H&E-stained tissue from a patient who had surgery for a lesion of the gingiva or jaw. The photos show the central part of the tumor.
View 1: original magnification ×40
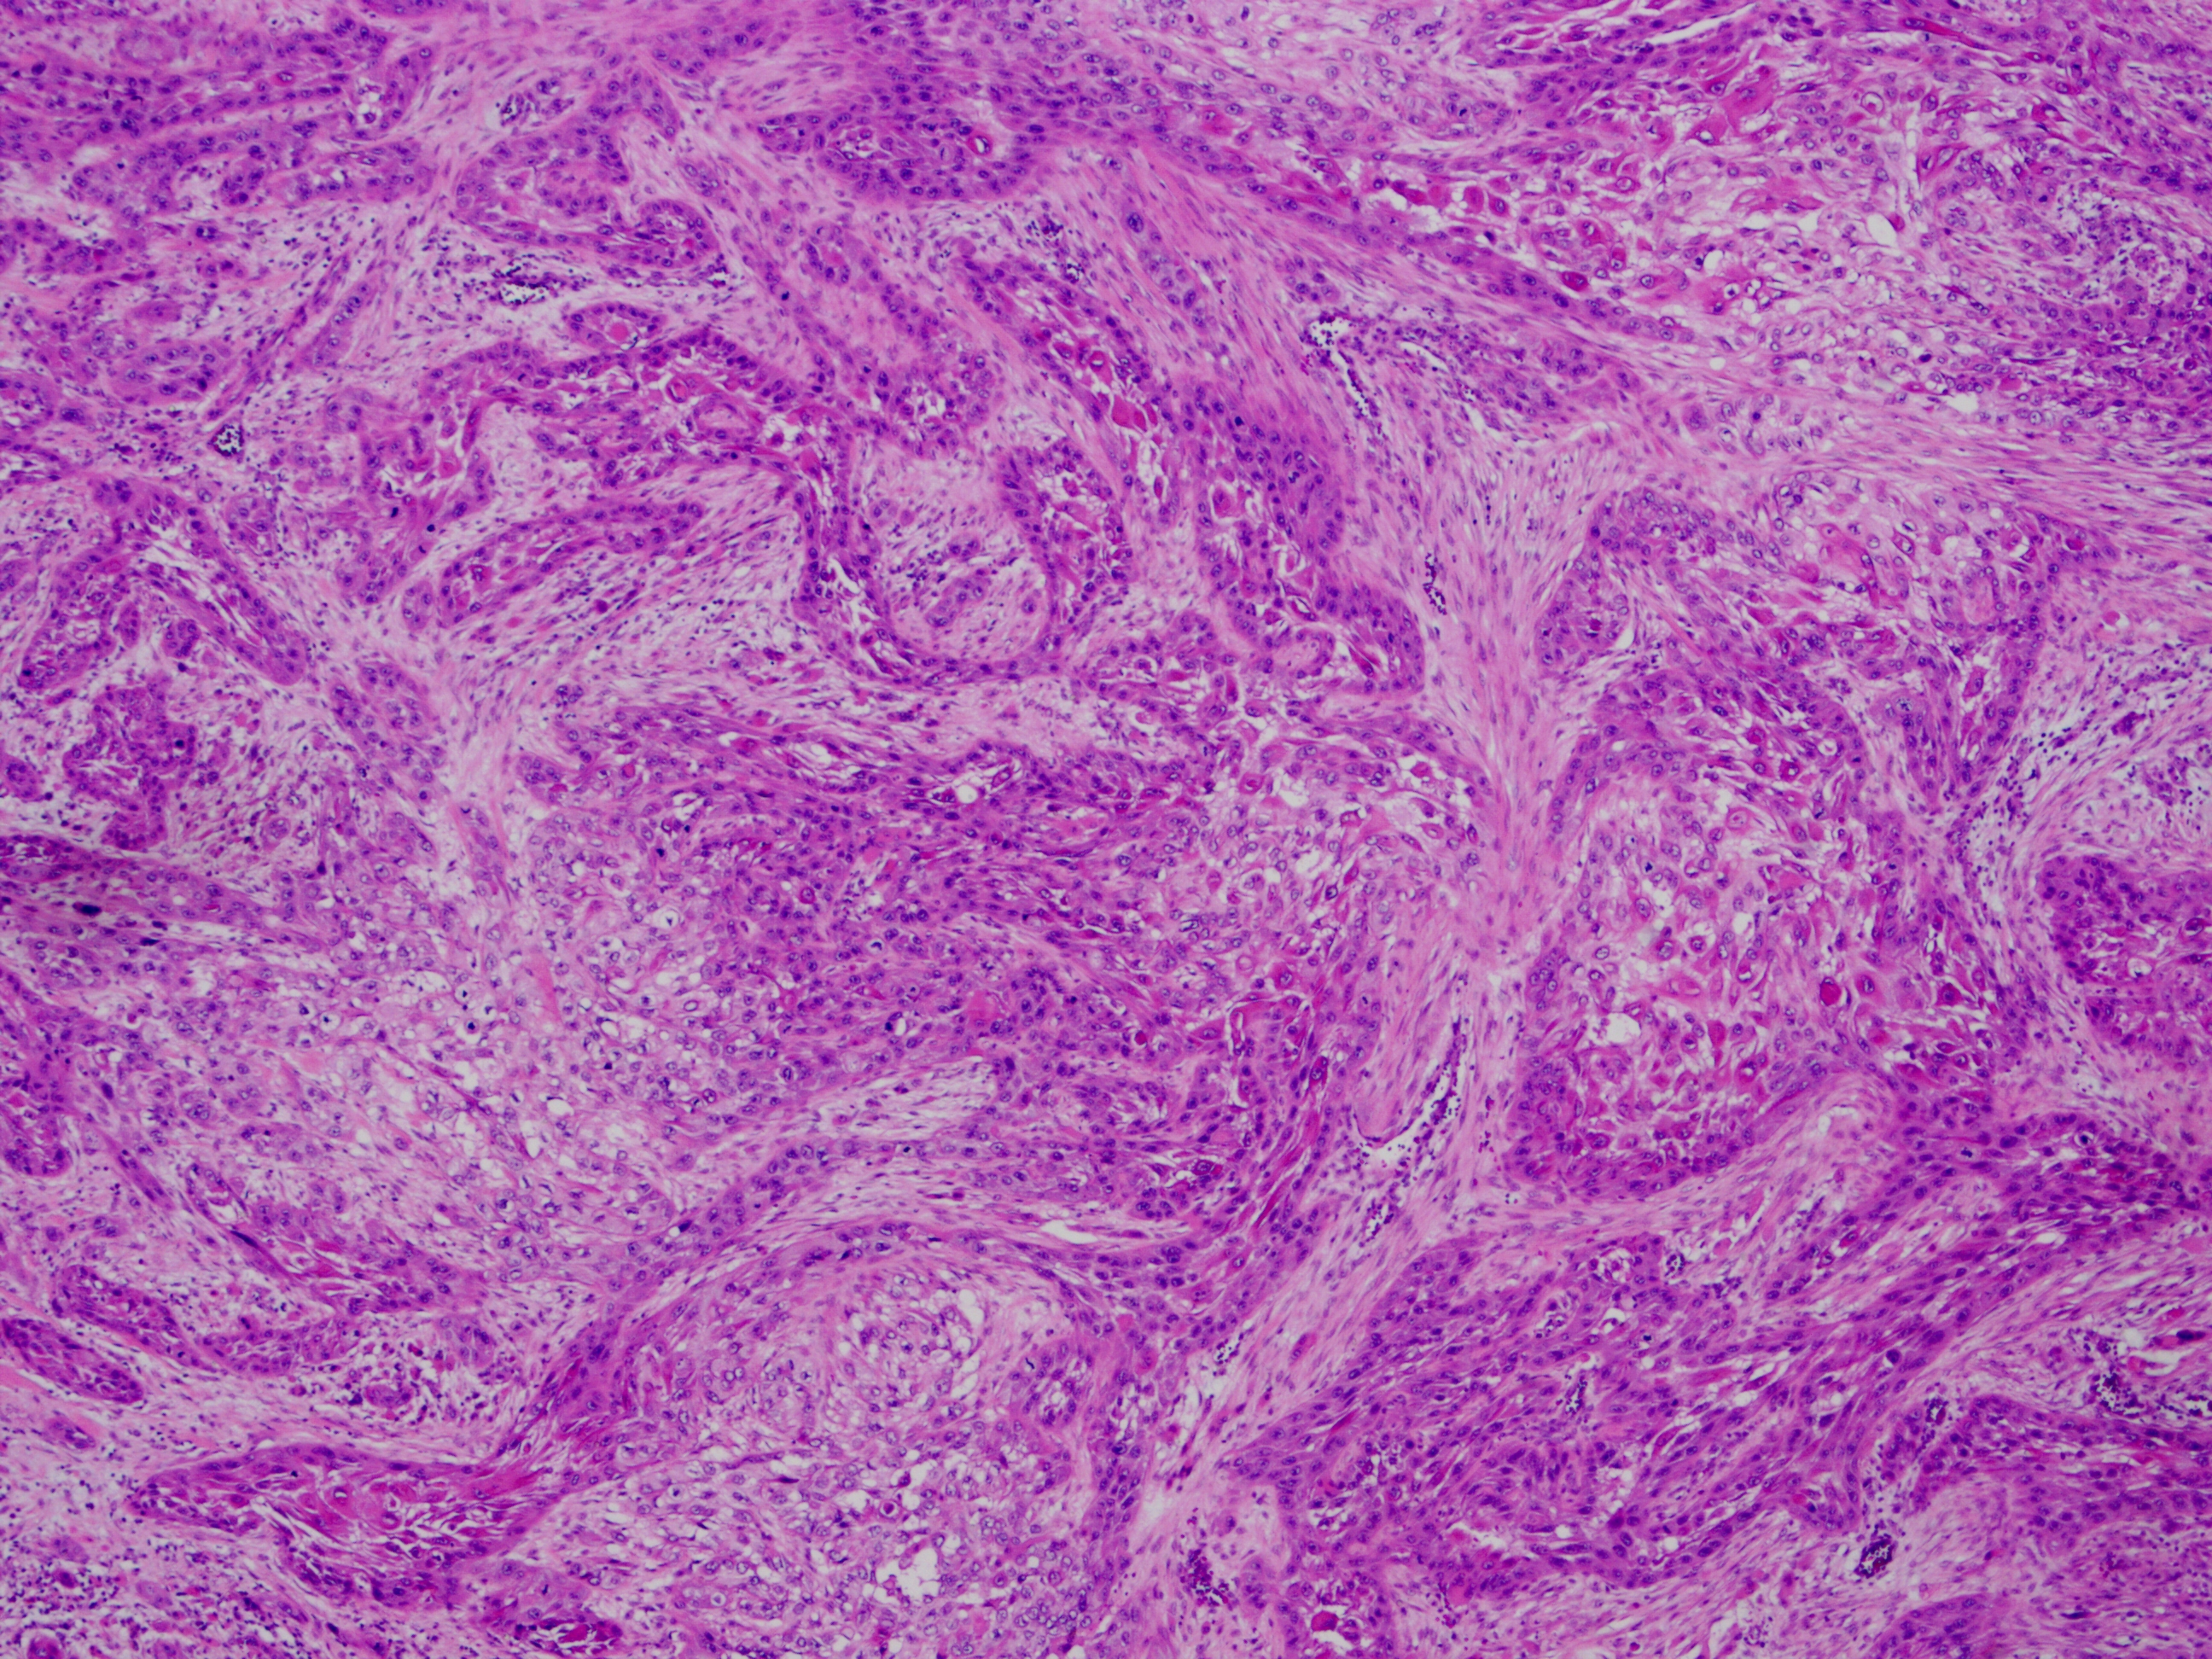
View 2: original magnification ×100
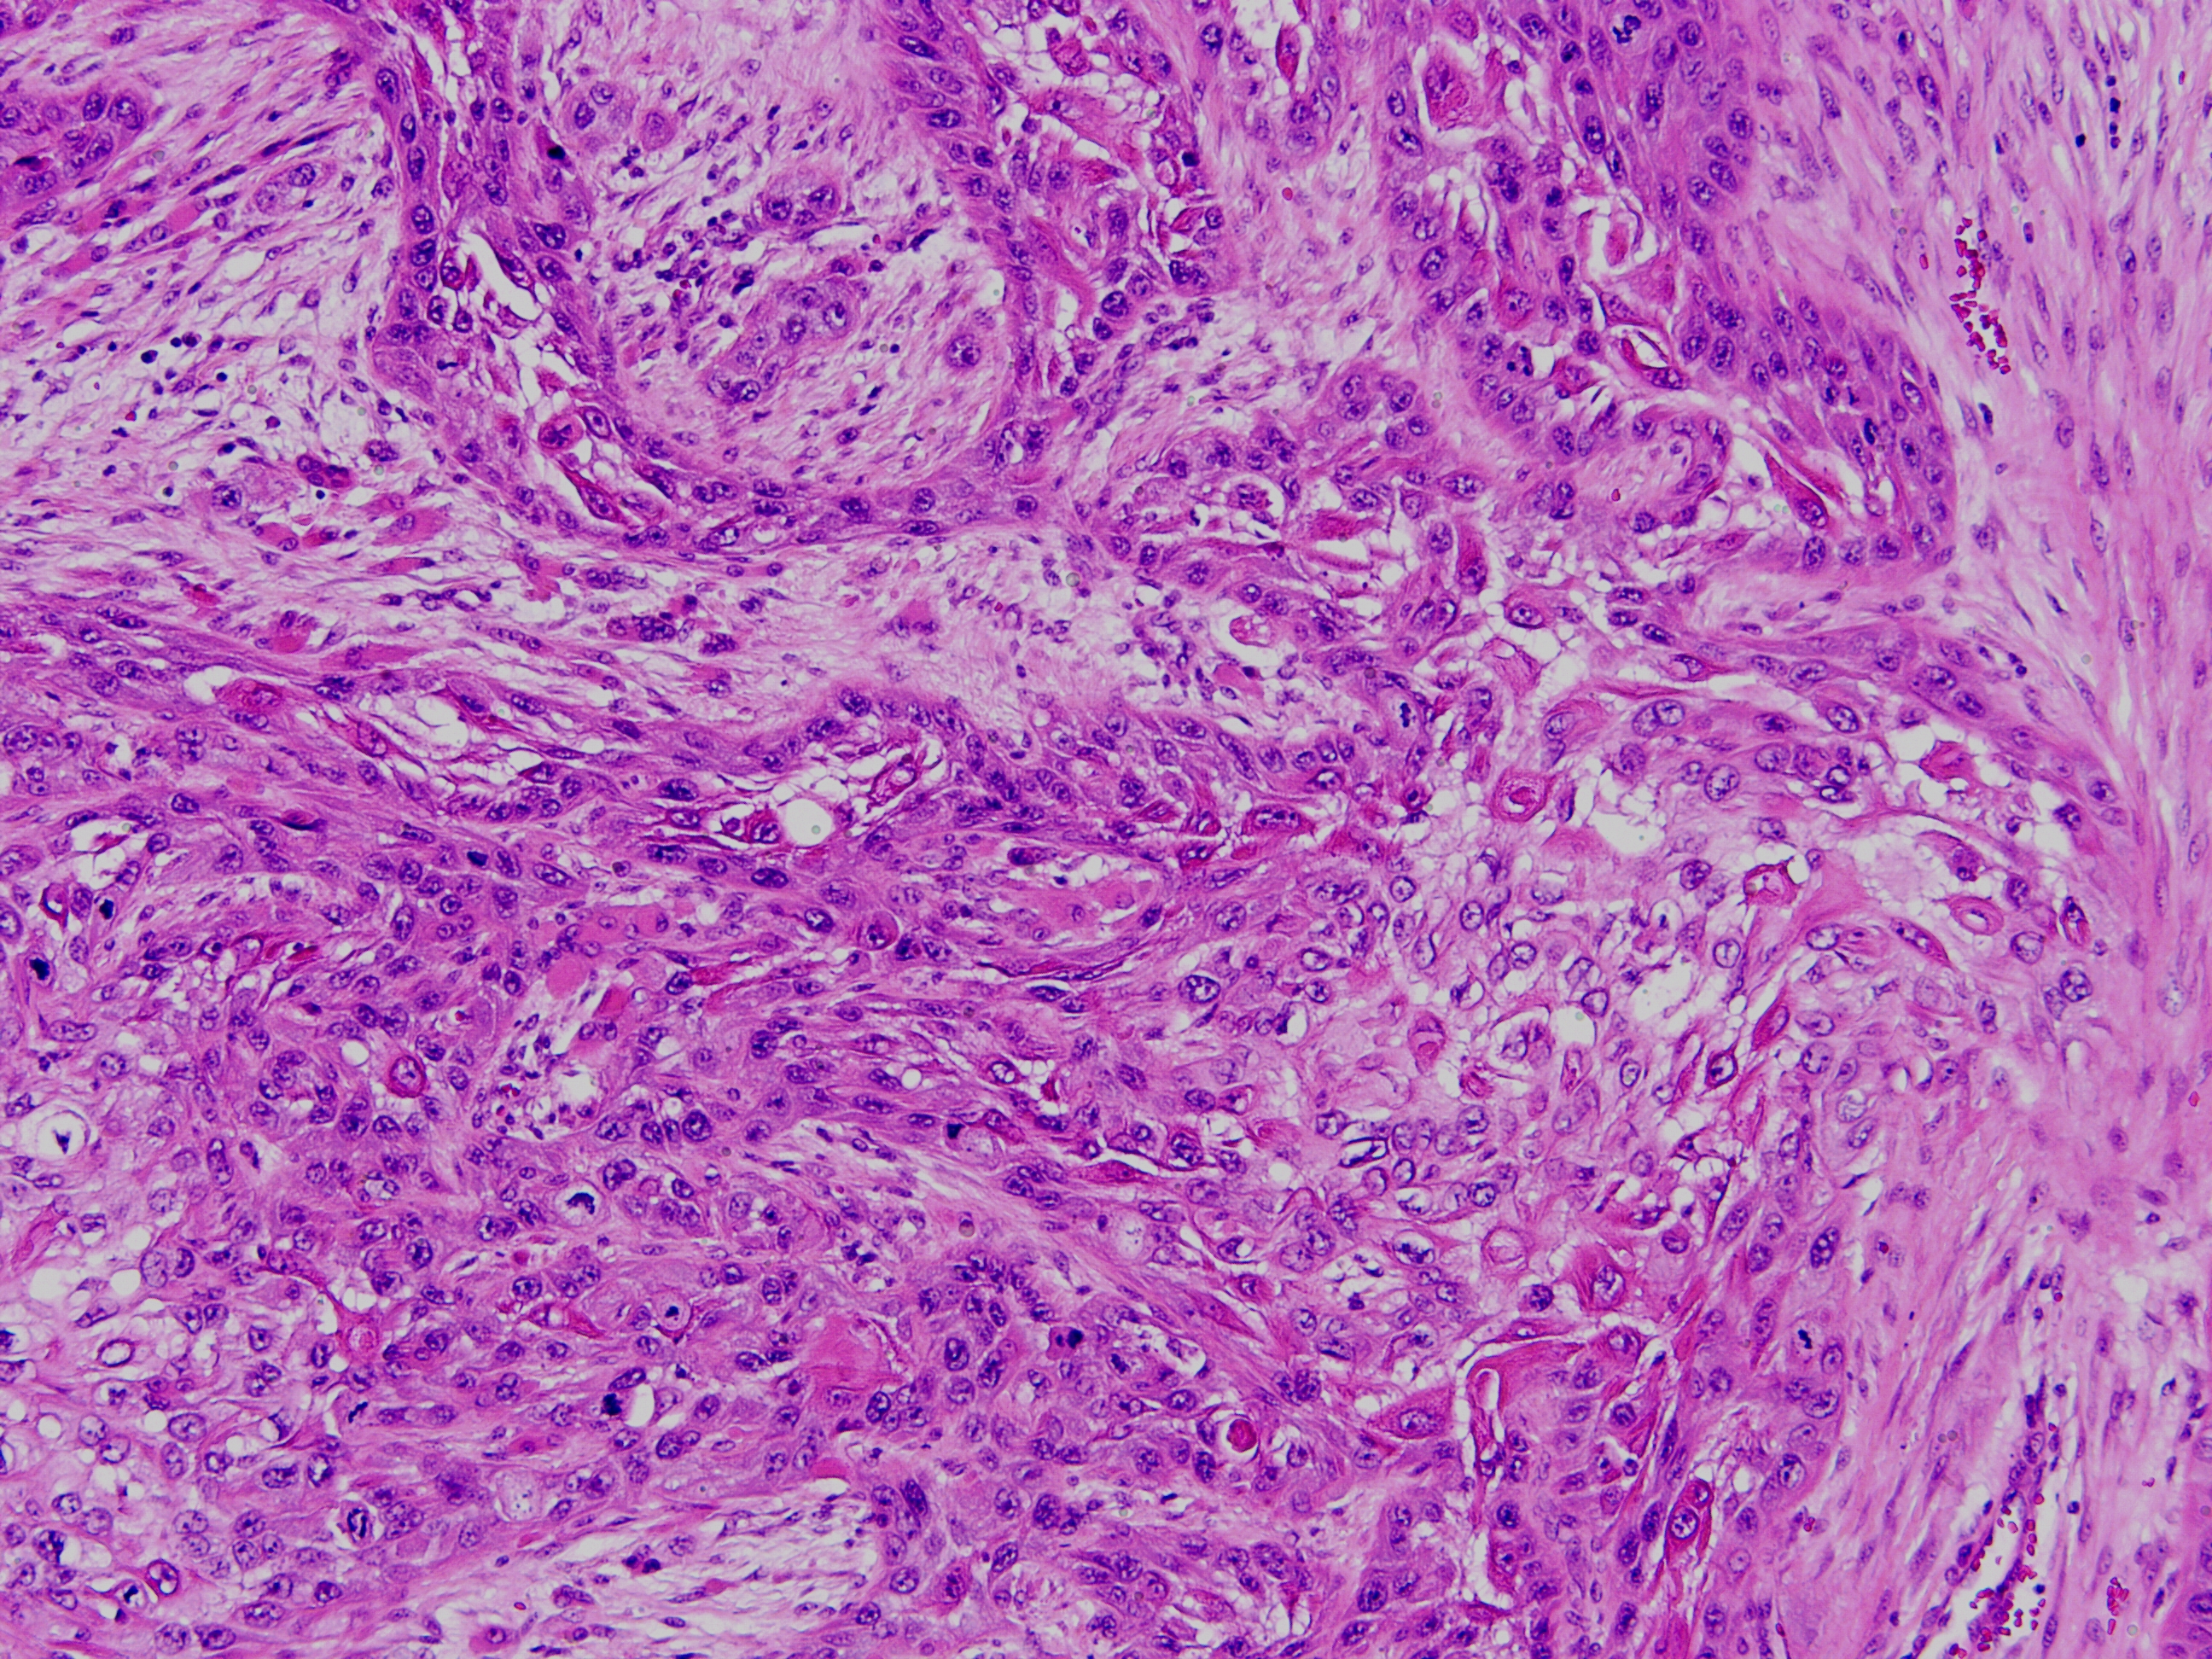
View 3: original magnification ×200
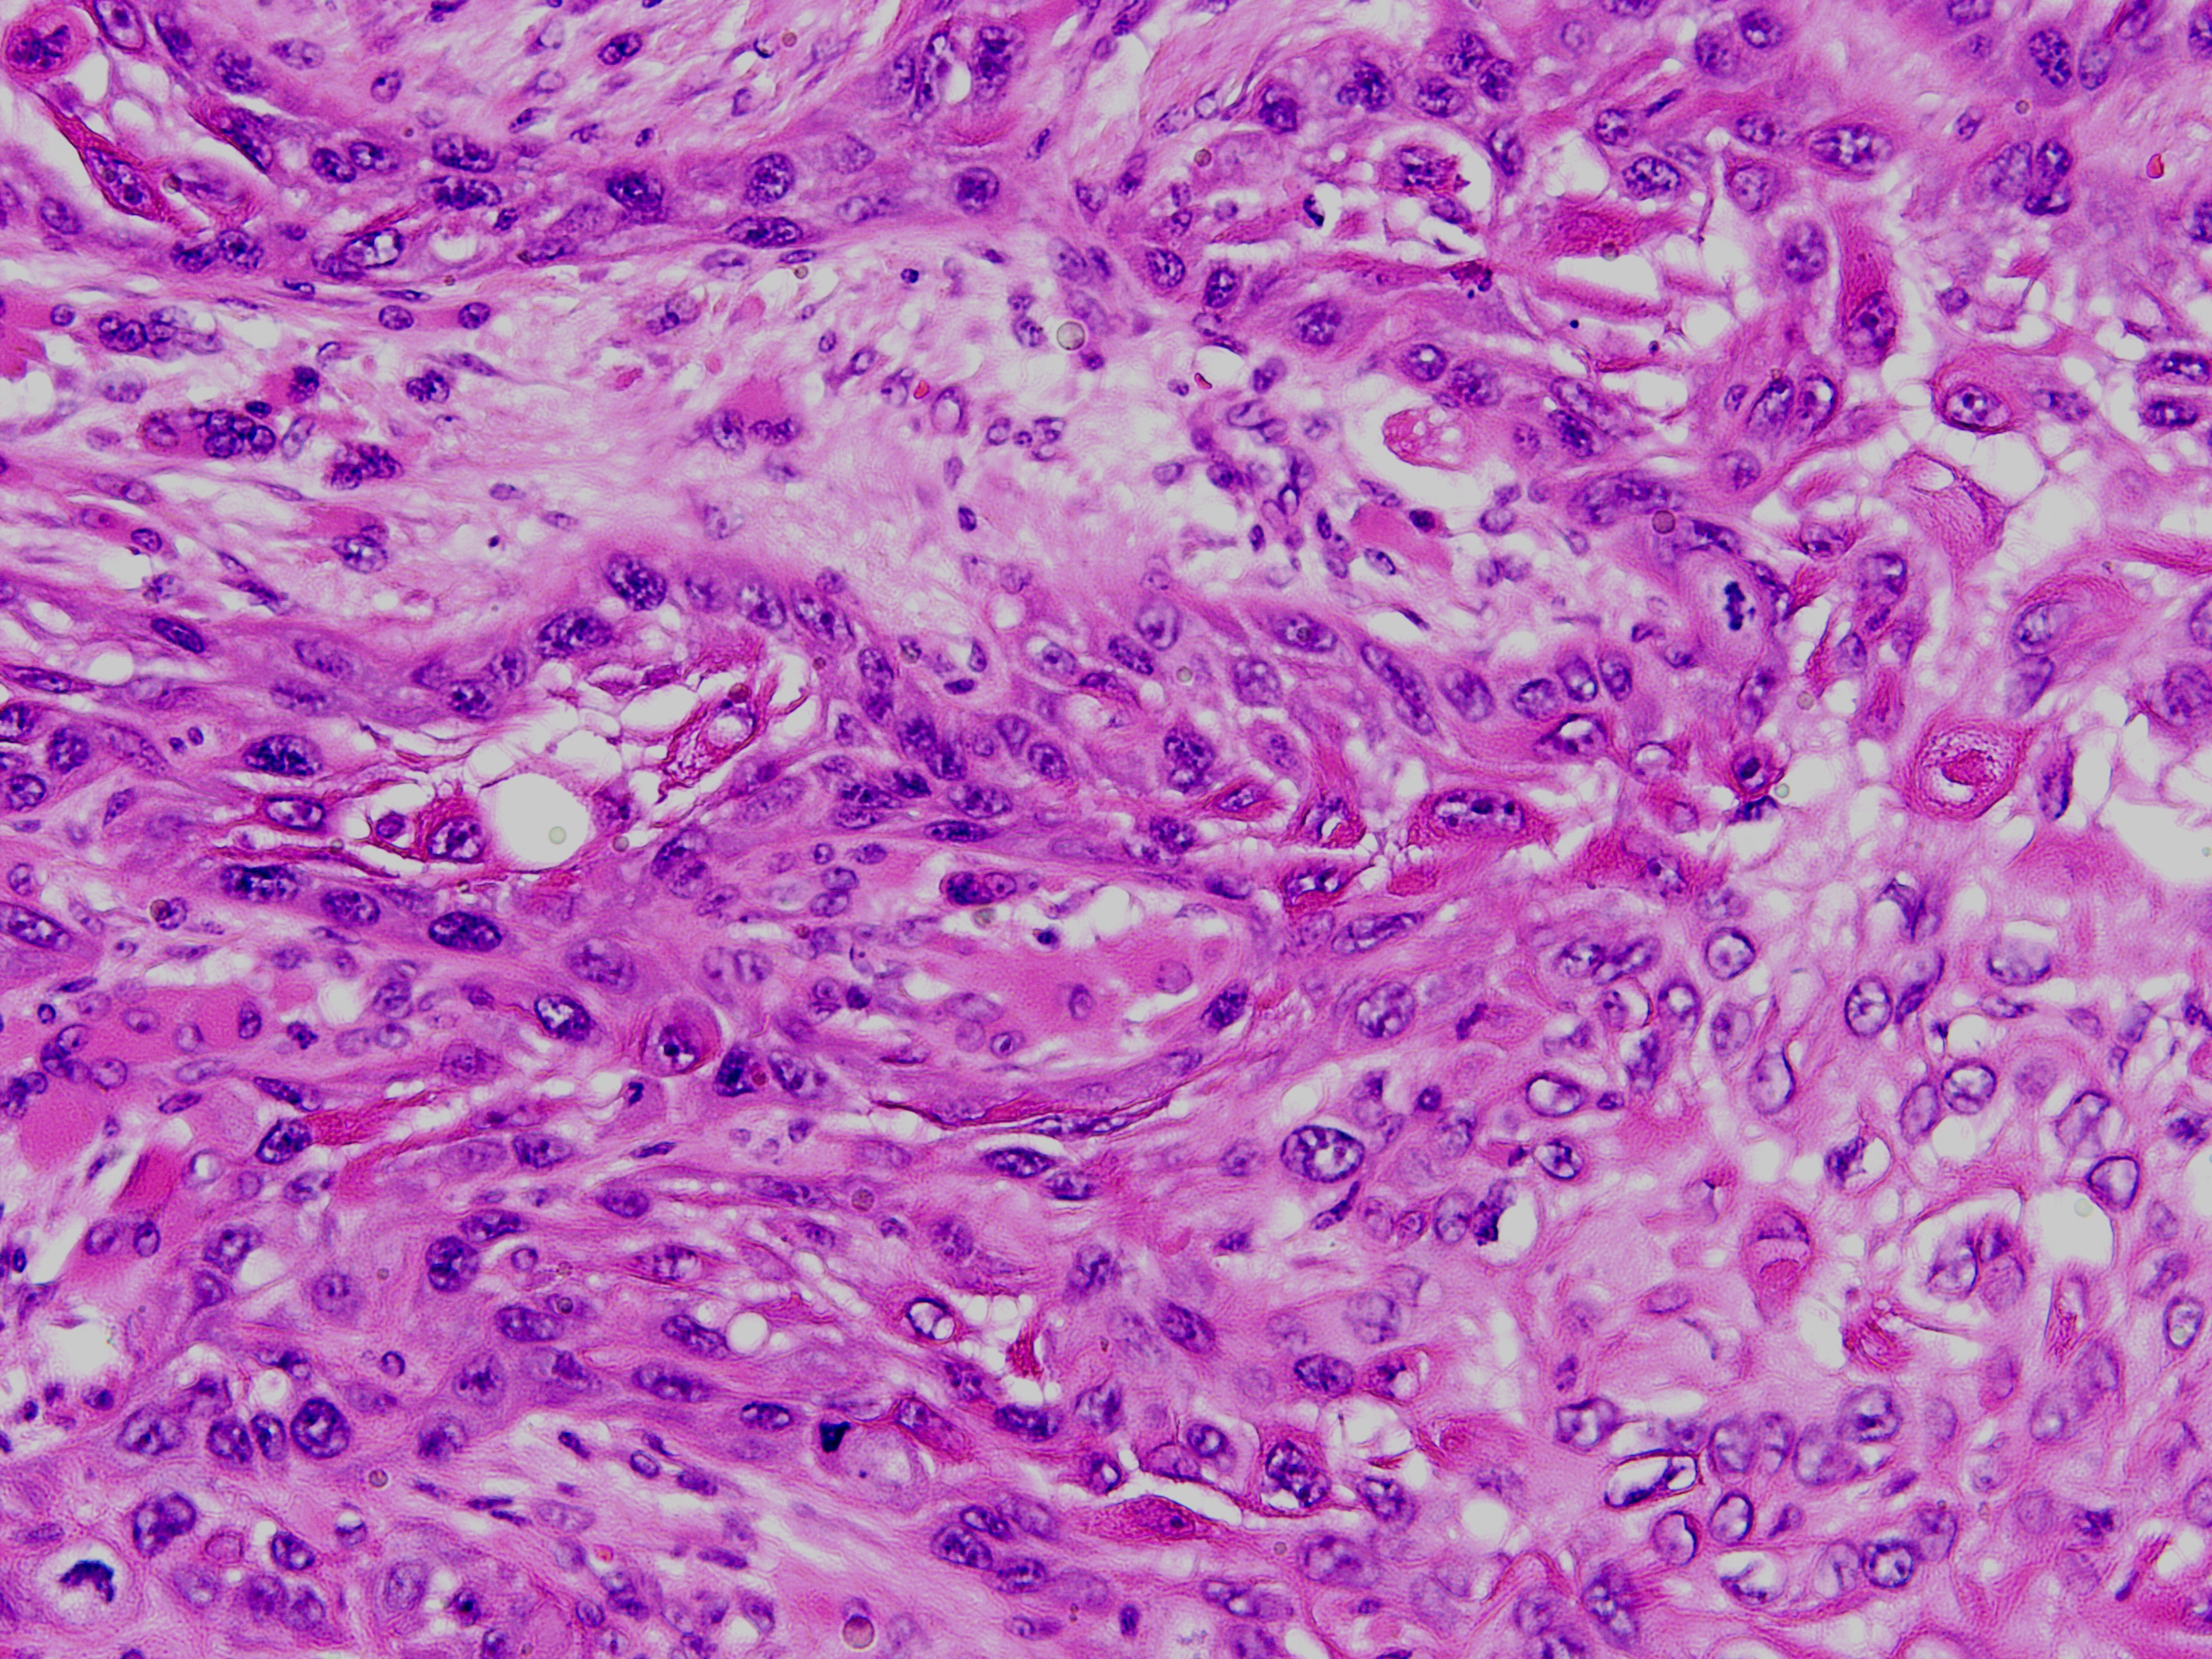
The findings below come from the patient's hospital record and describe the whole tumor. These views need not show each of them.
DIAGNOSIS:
Oral squamous cell carcinoma, moderately differentiated.
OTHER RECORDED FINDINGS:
Recorded findings include metastasis to head and neck lymph nodes. There is no record of vascular invasion or perineural invasion. The resection margin was recorded as negative.